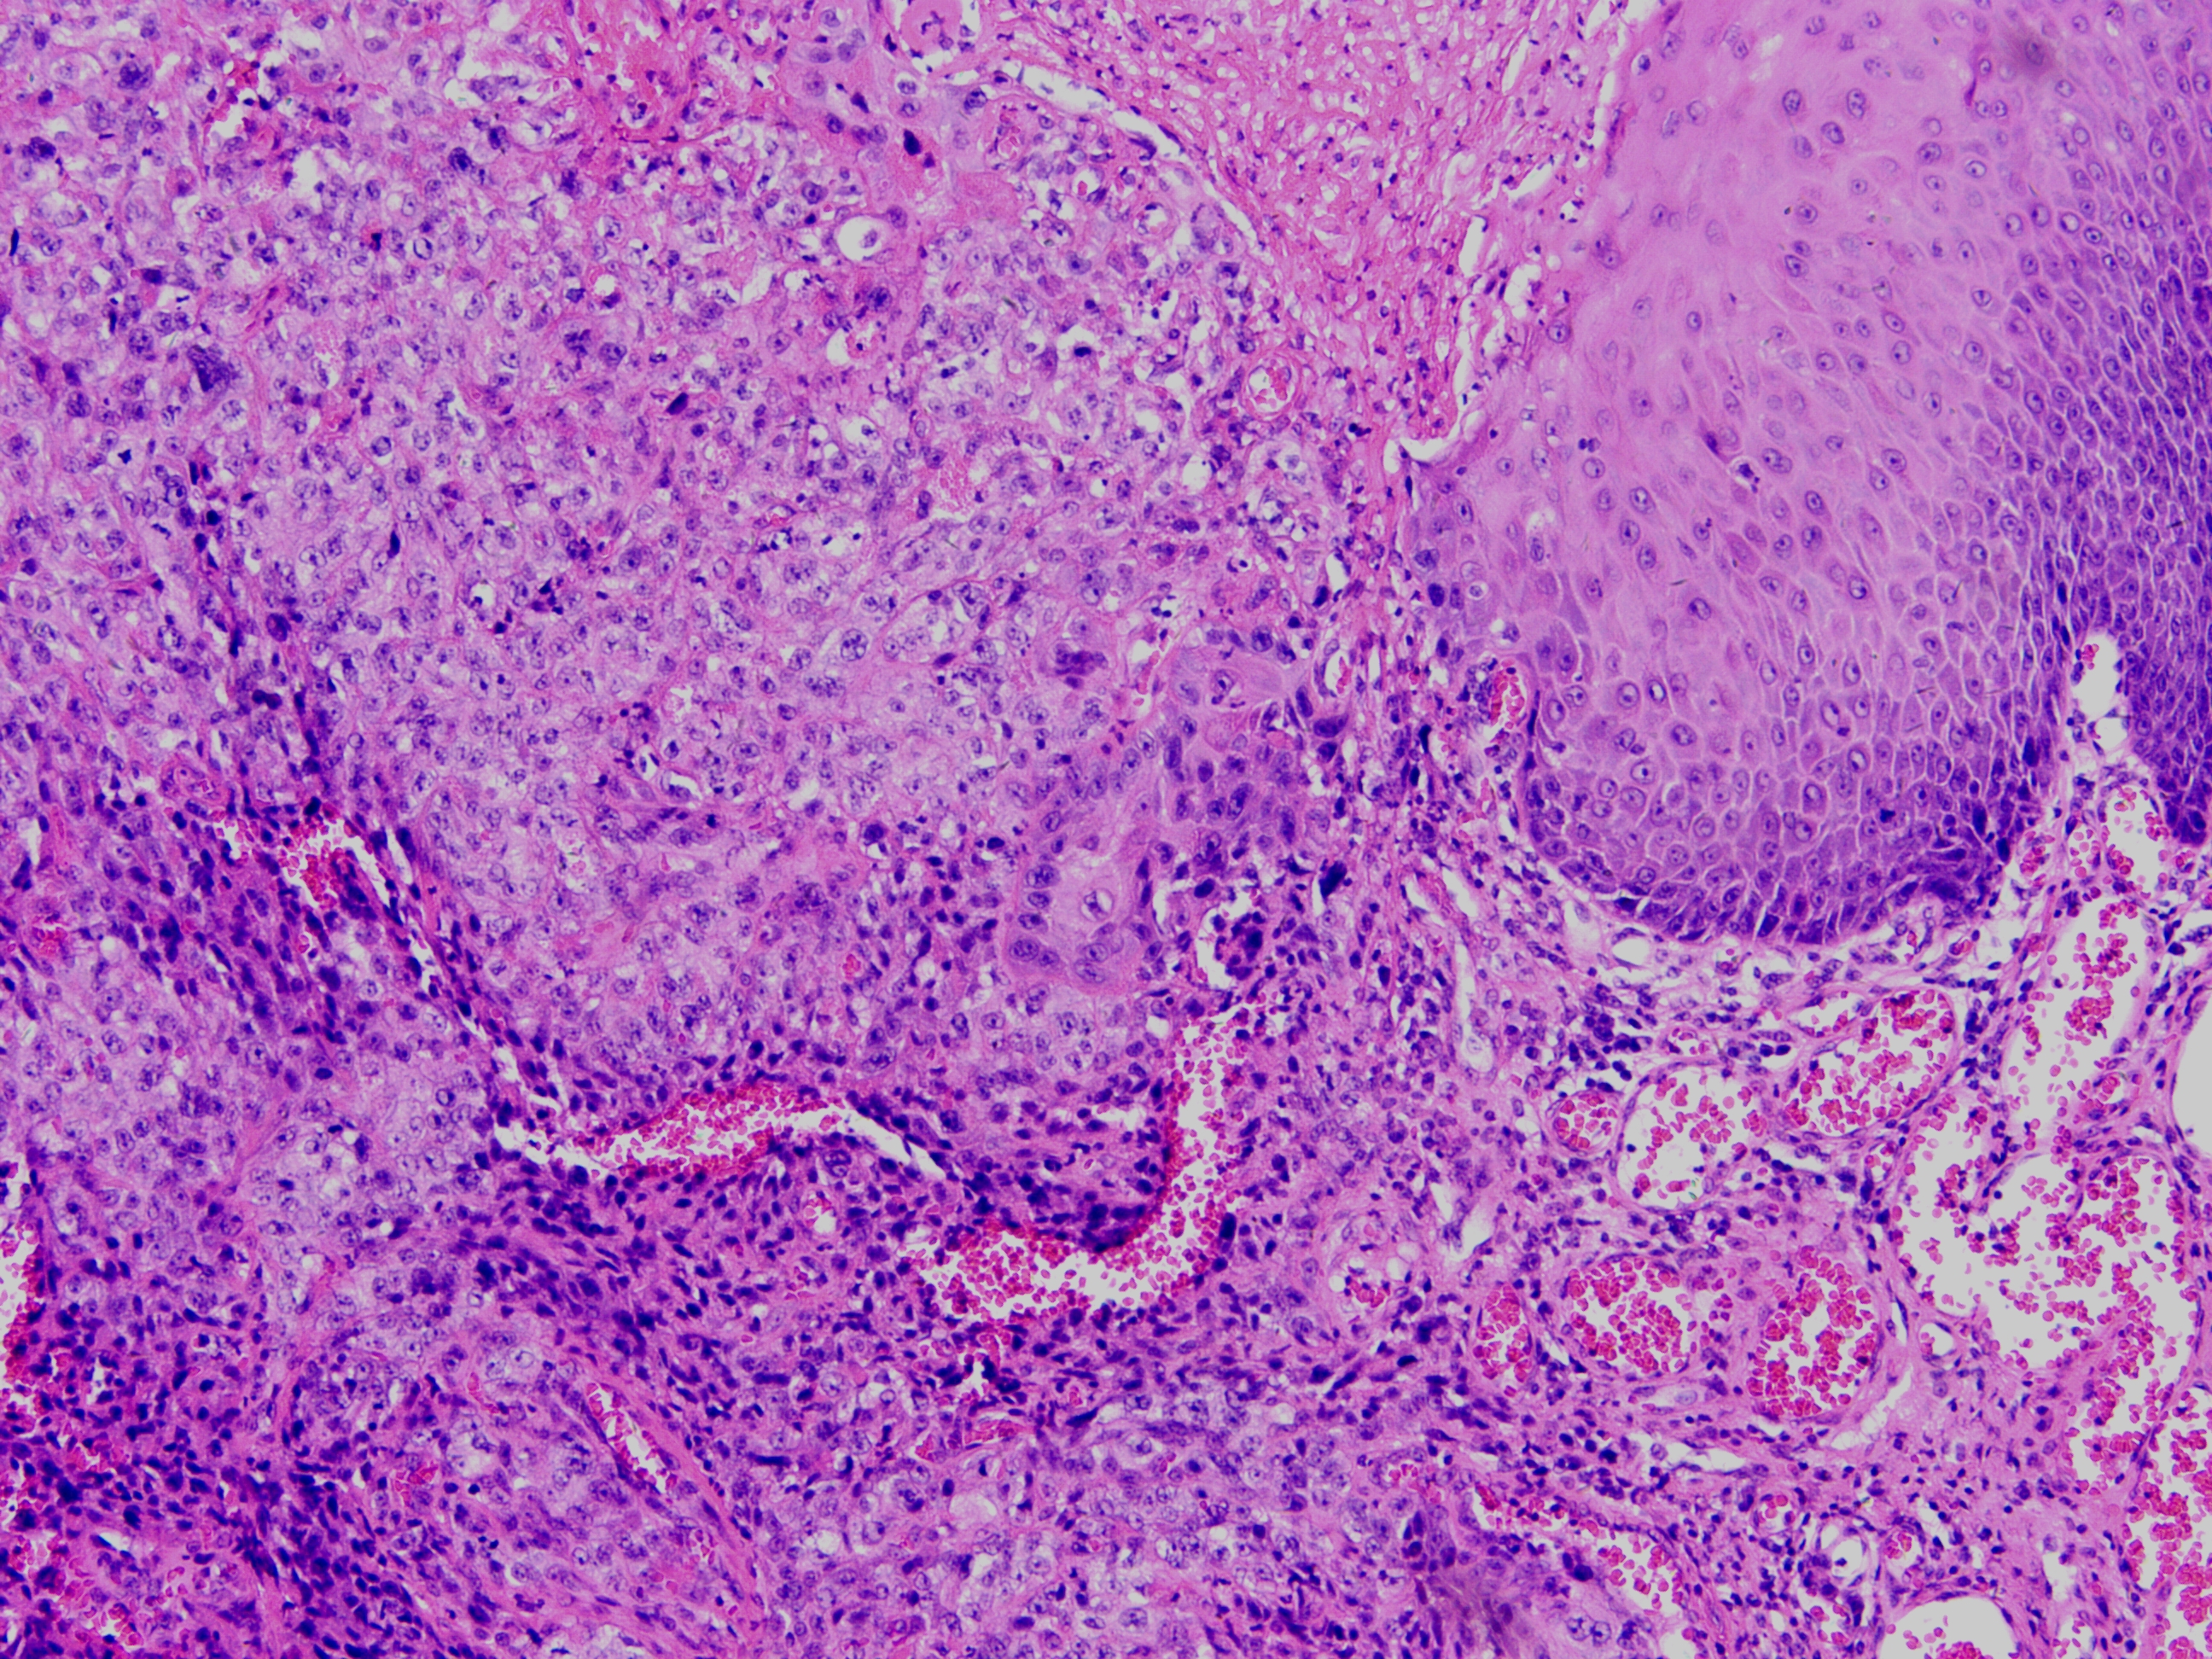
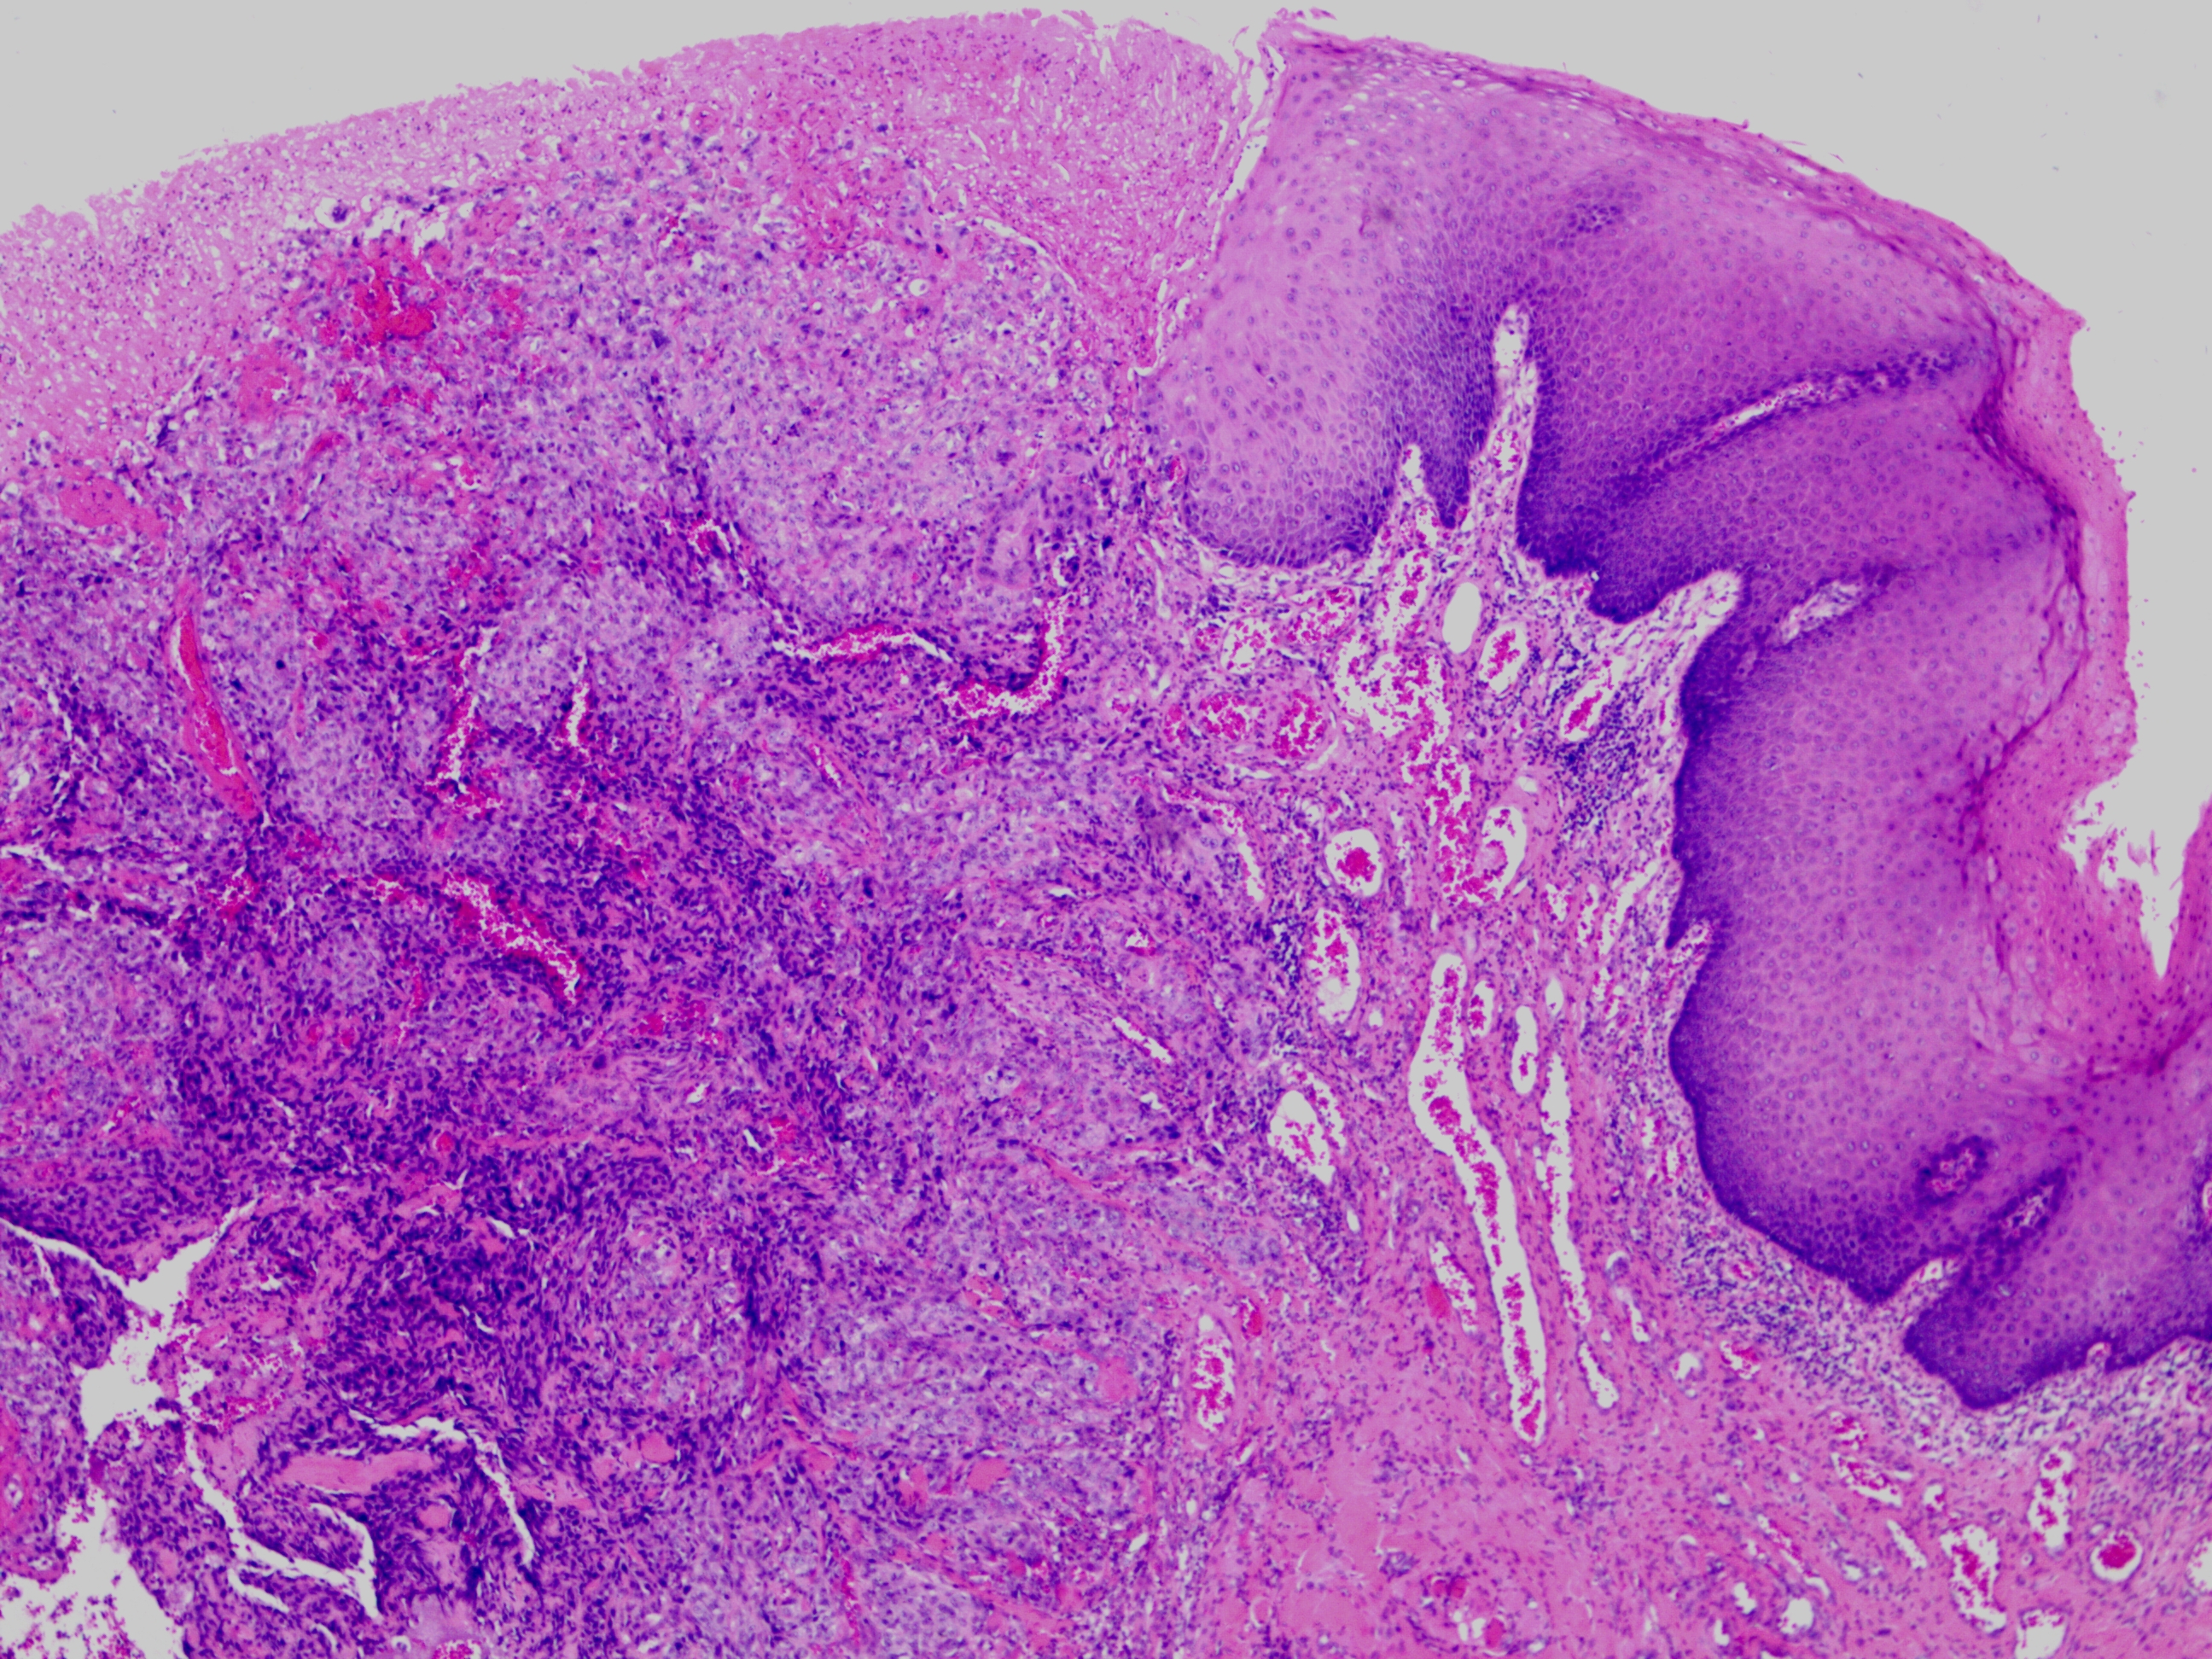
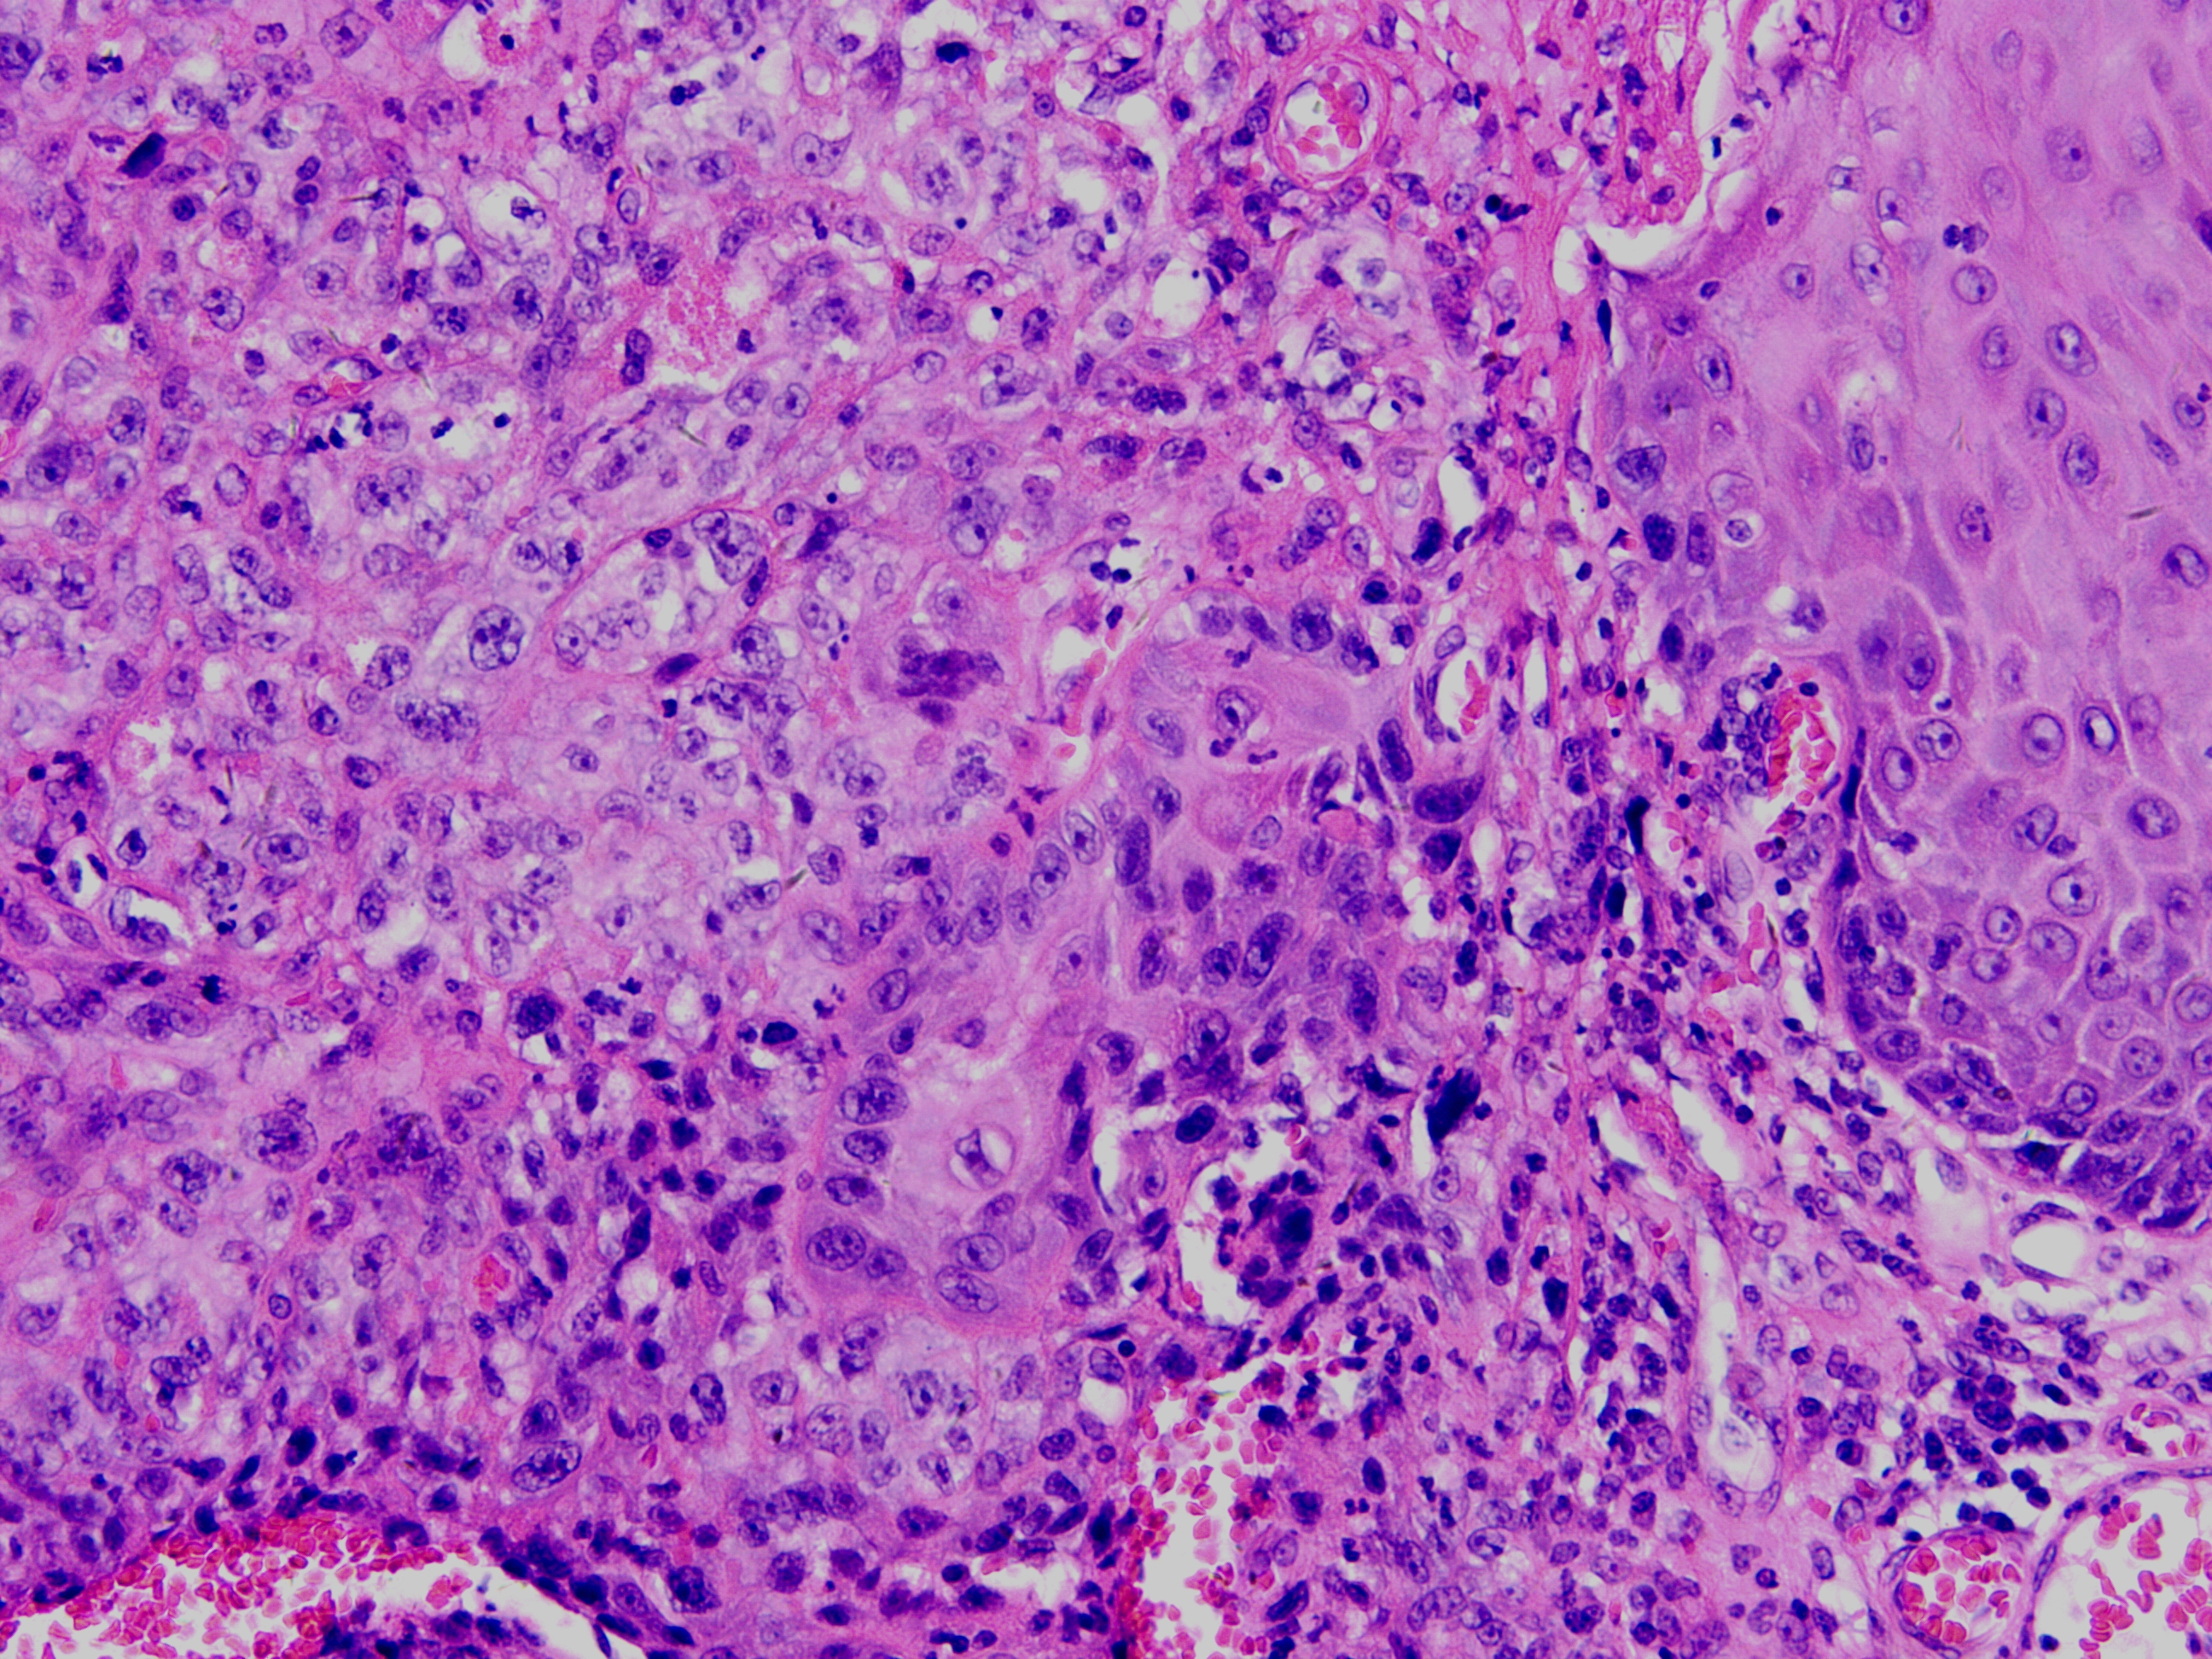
H&E section from the tongue showing the lesion at ×100, ×40 and ×200, in that order.
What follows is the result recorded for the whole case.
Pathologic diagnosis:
Poorly differentiated squamous cell carcinoma (G3).